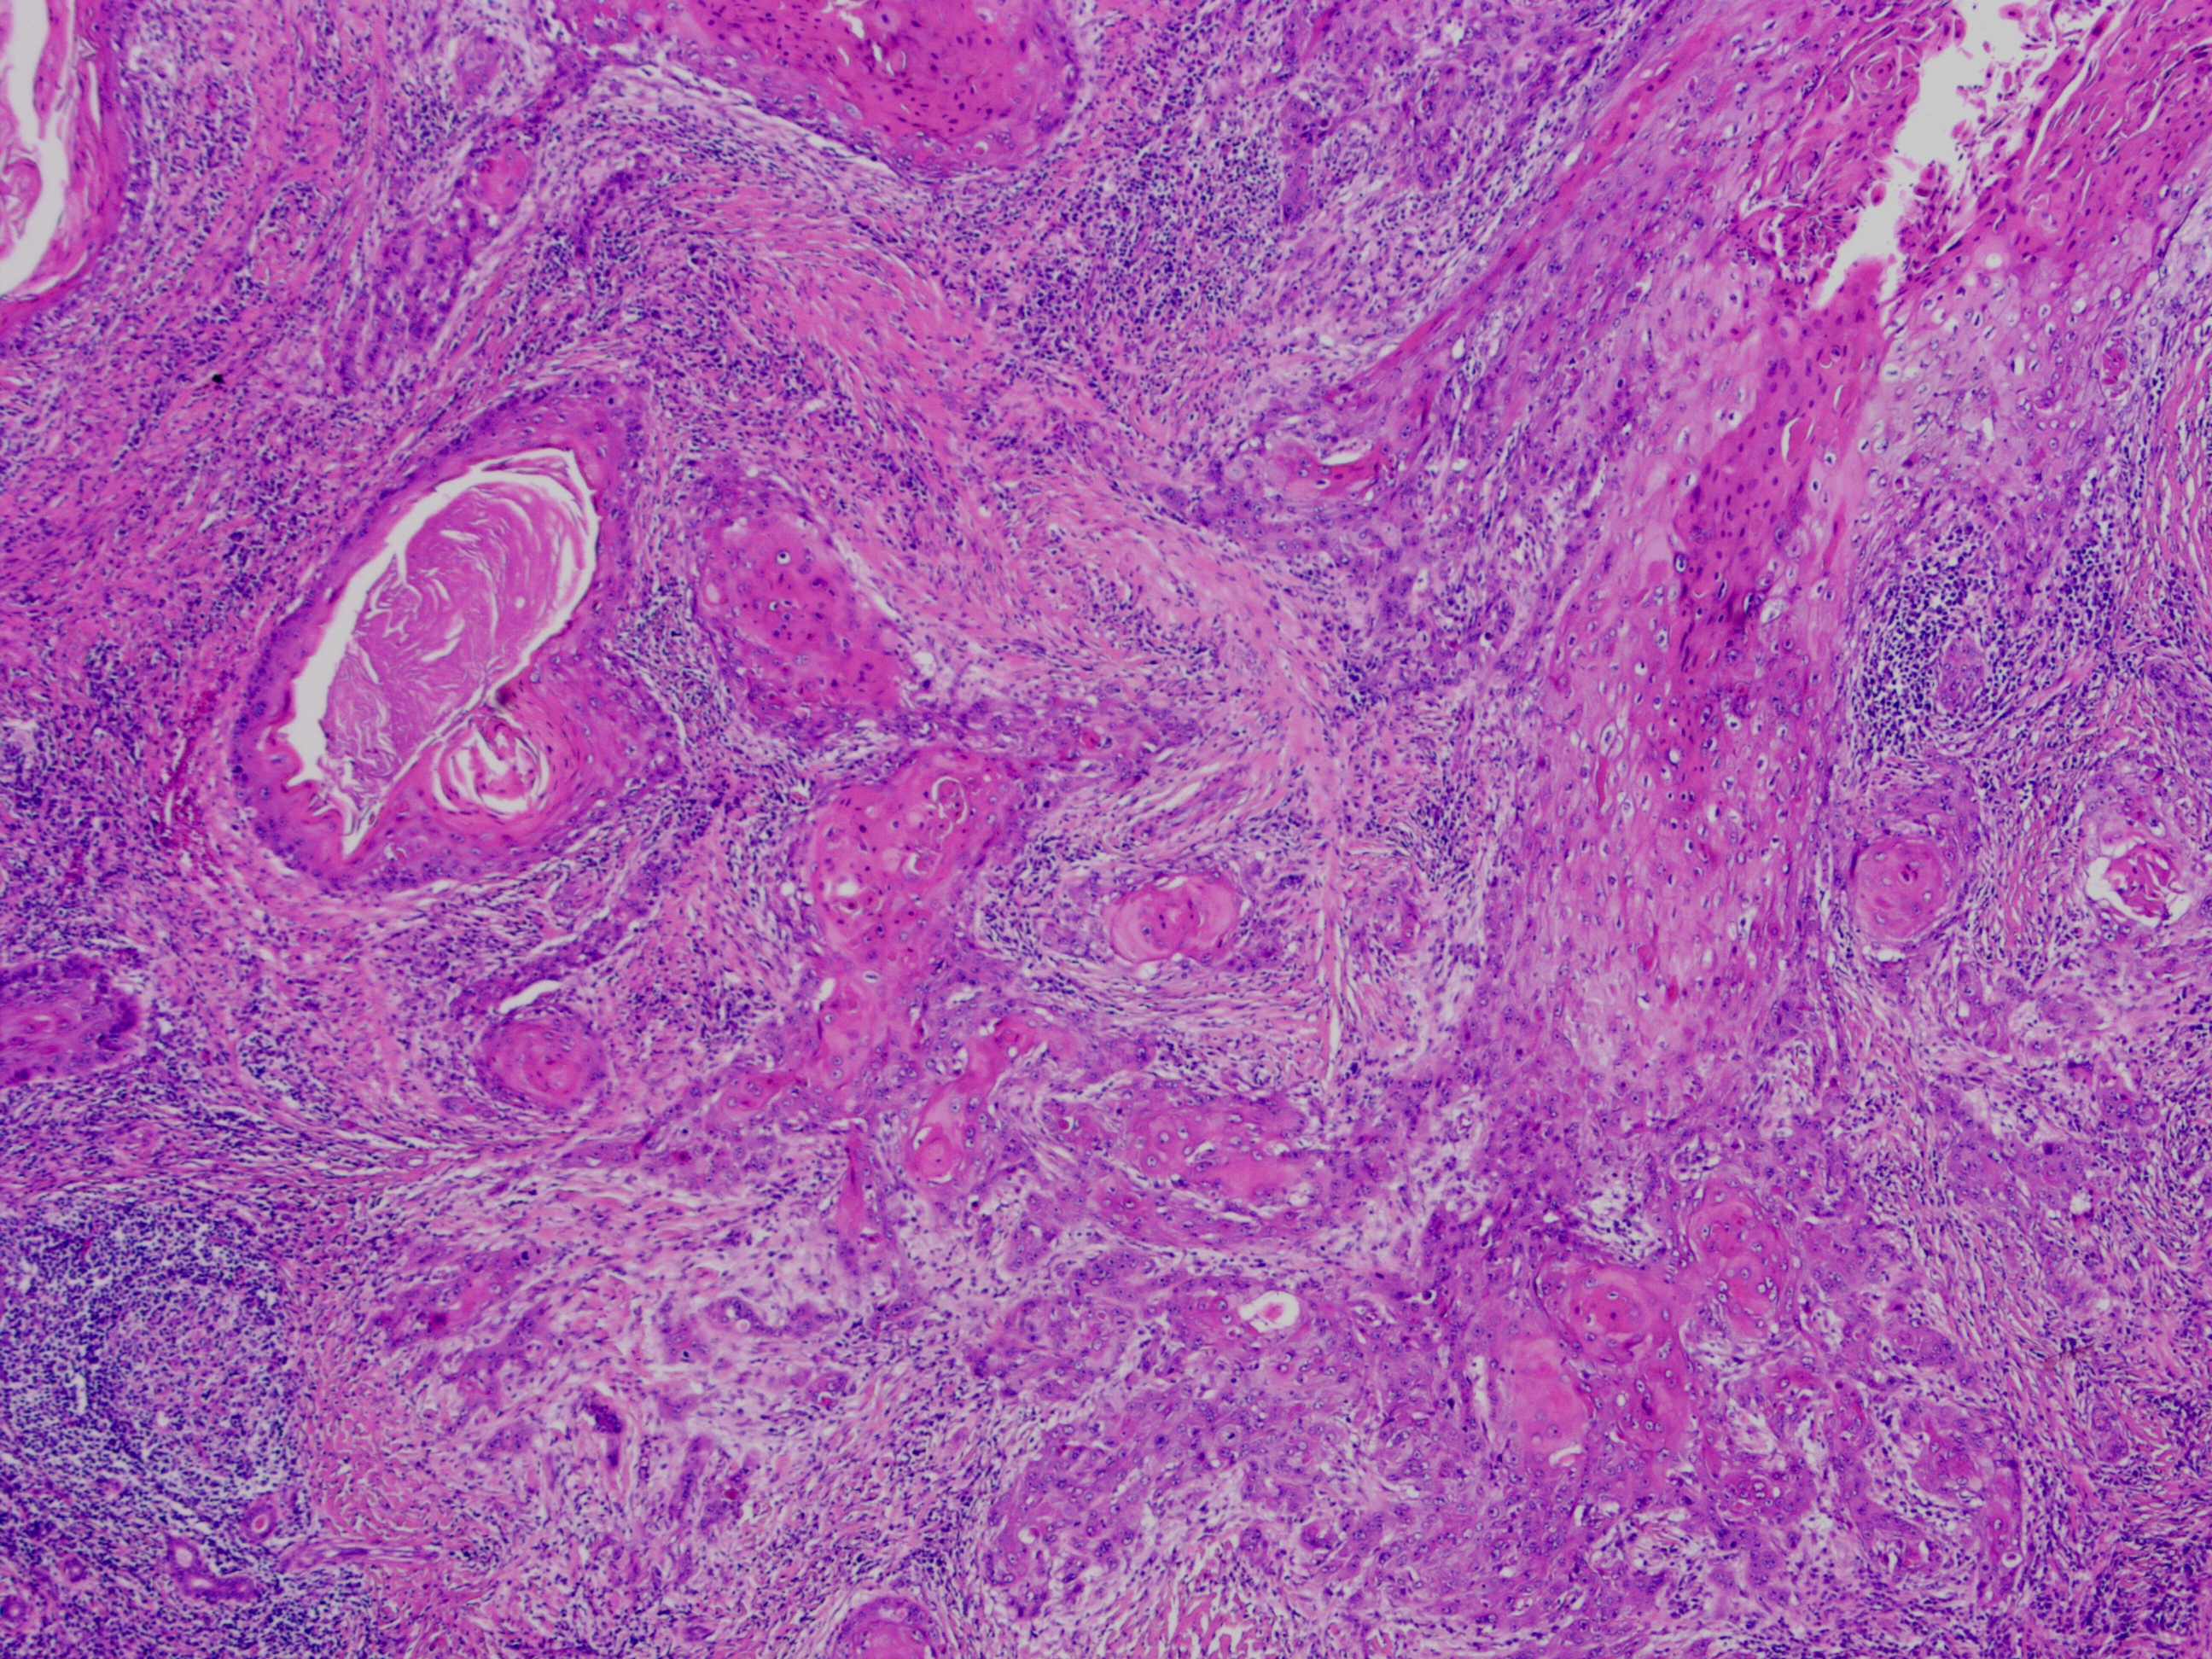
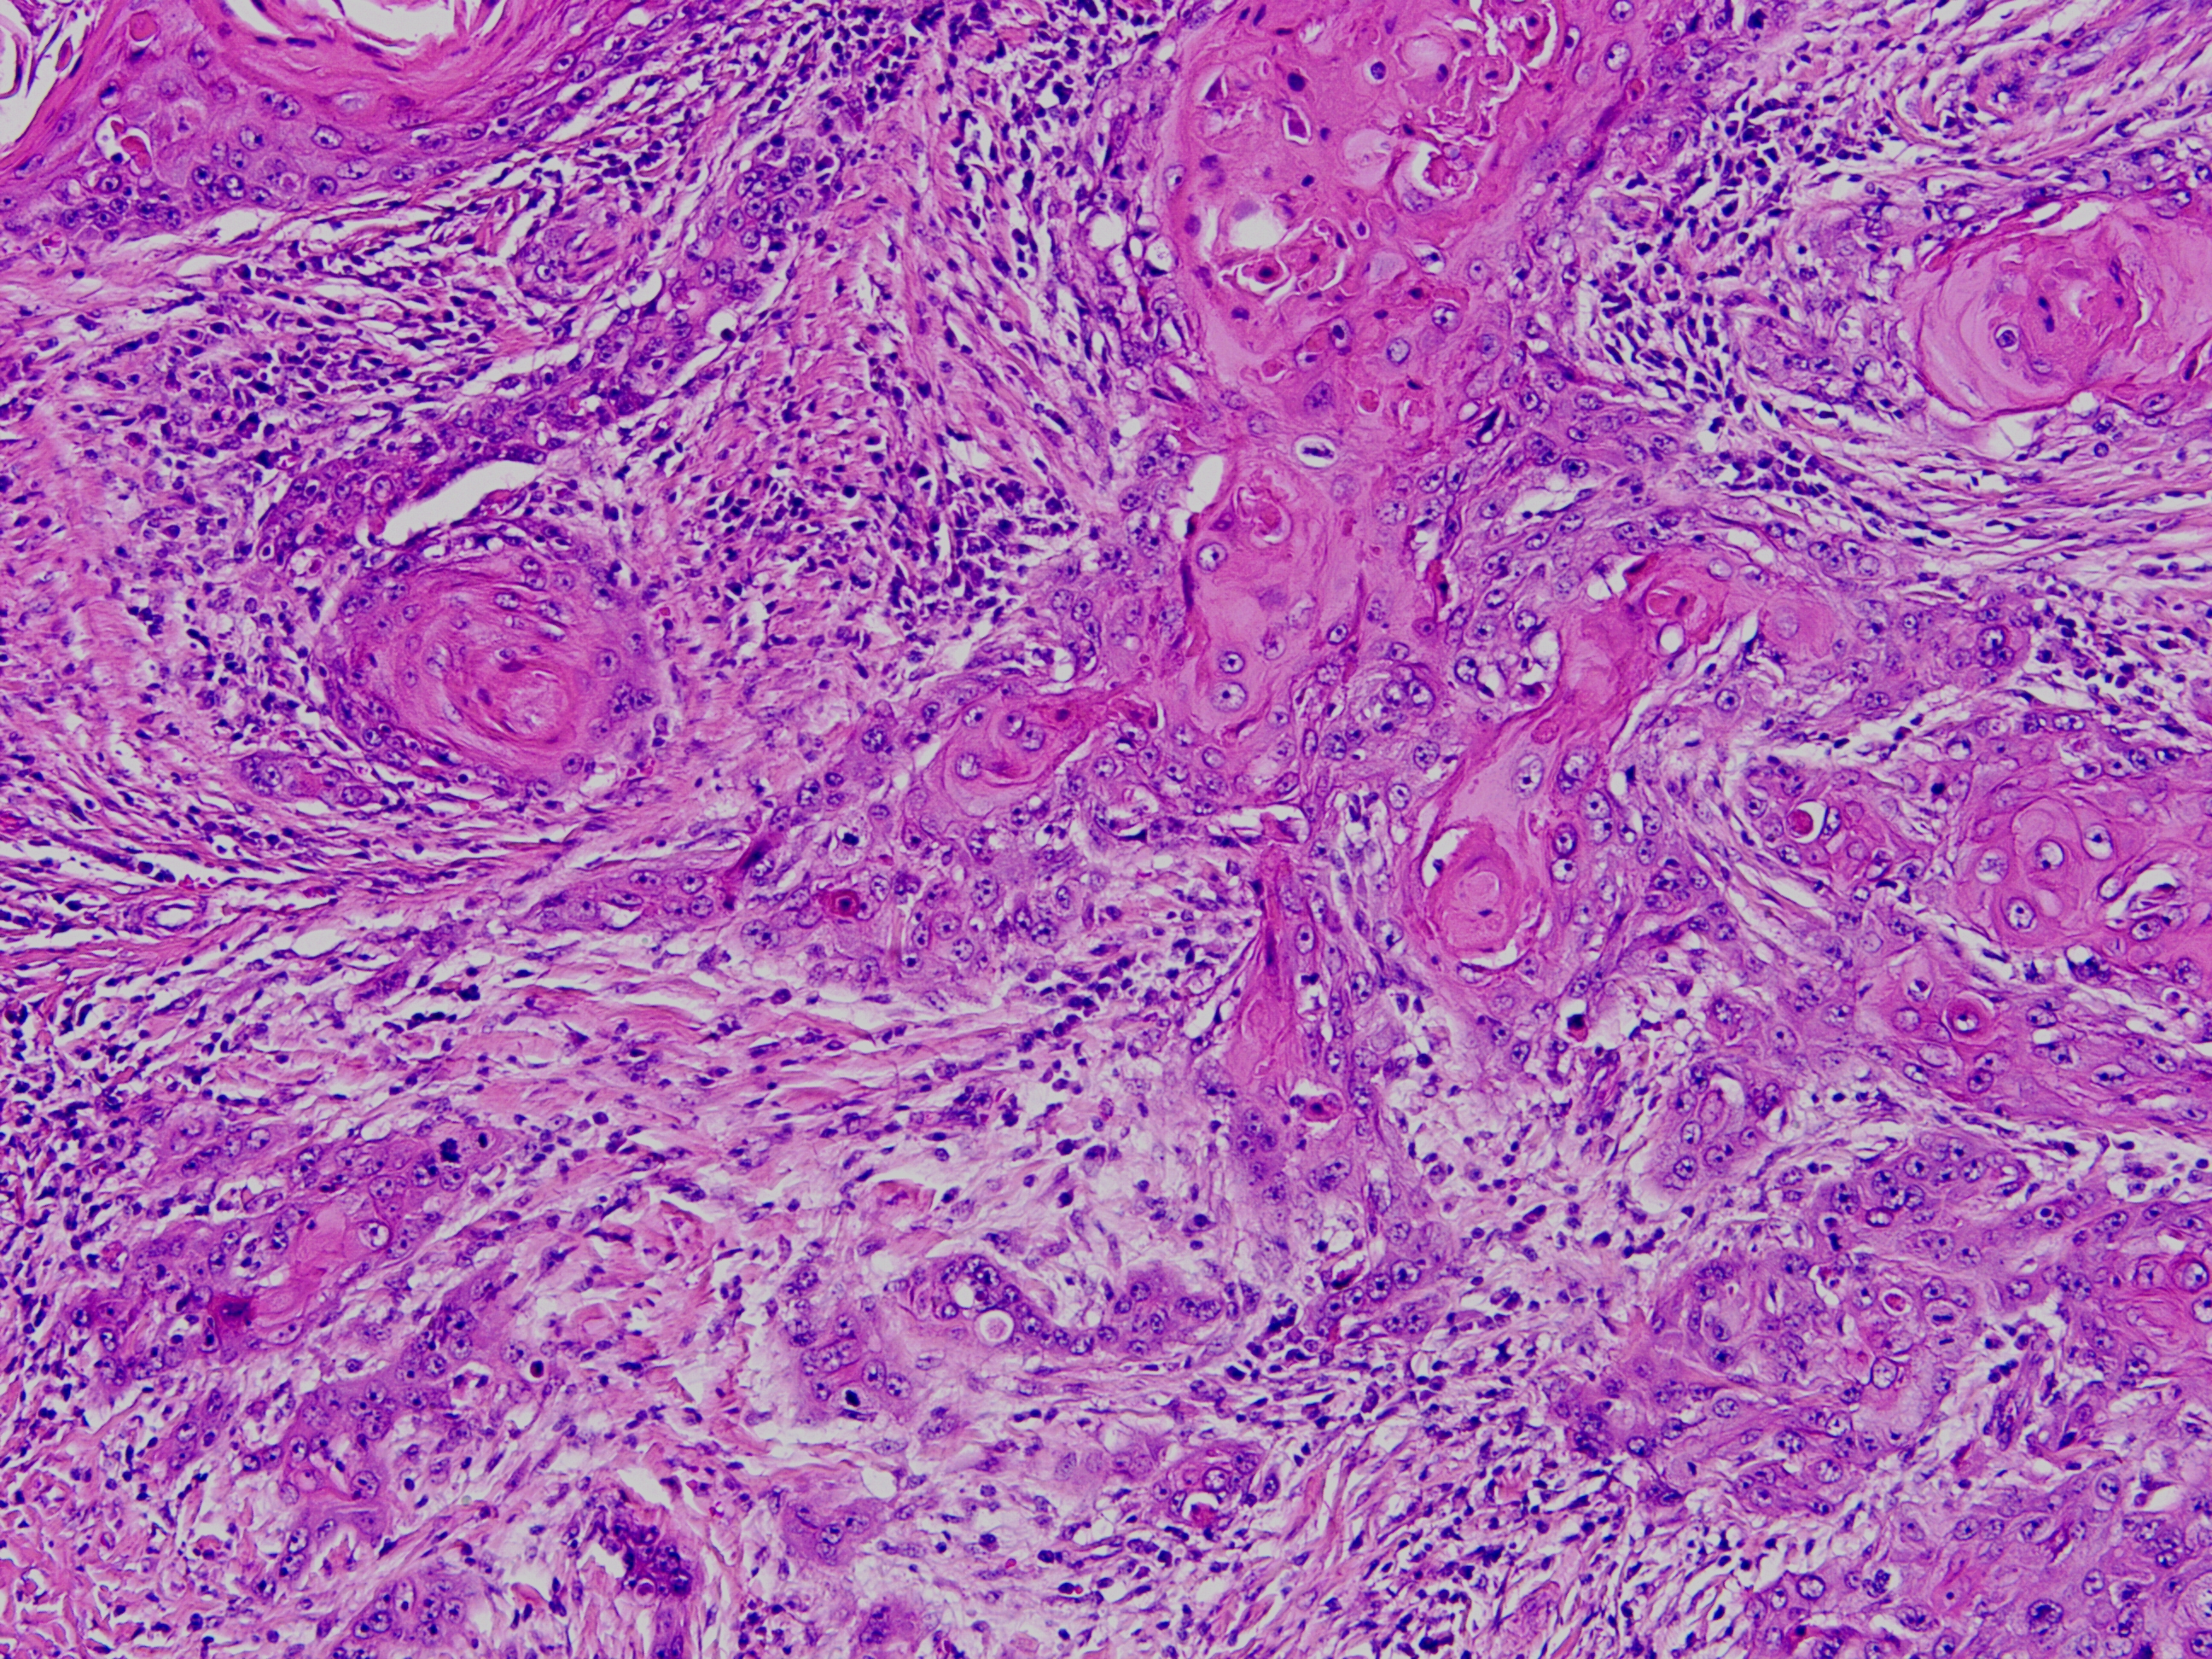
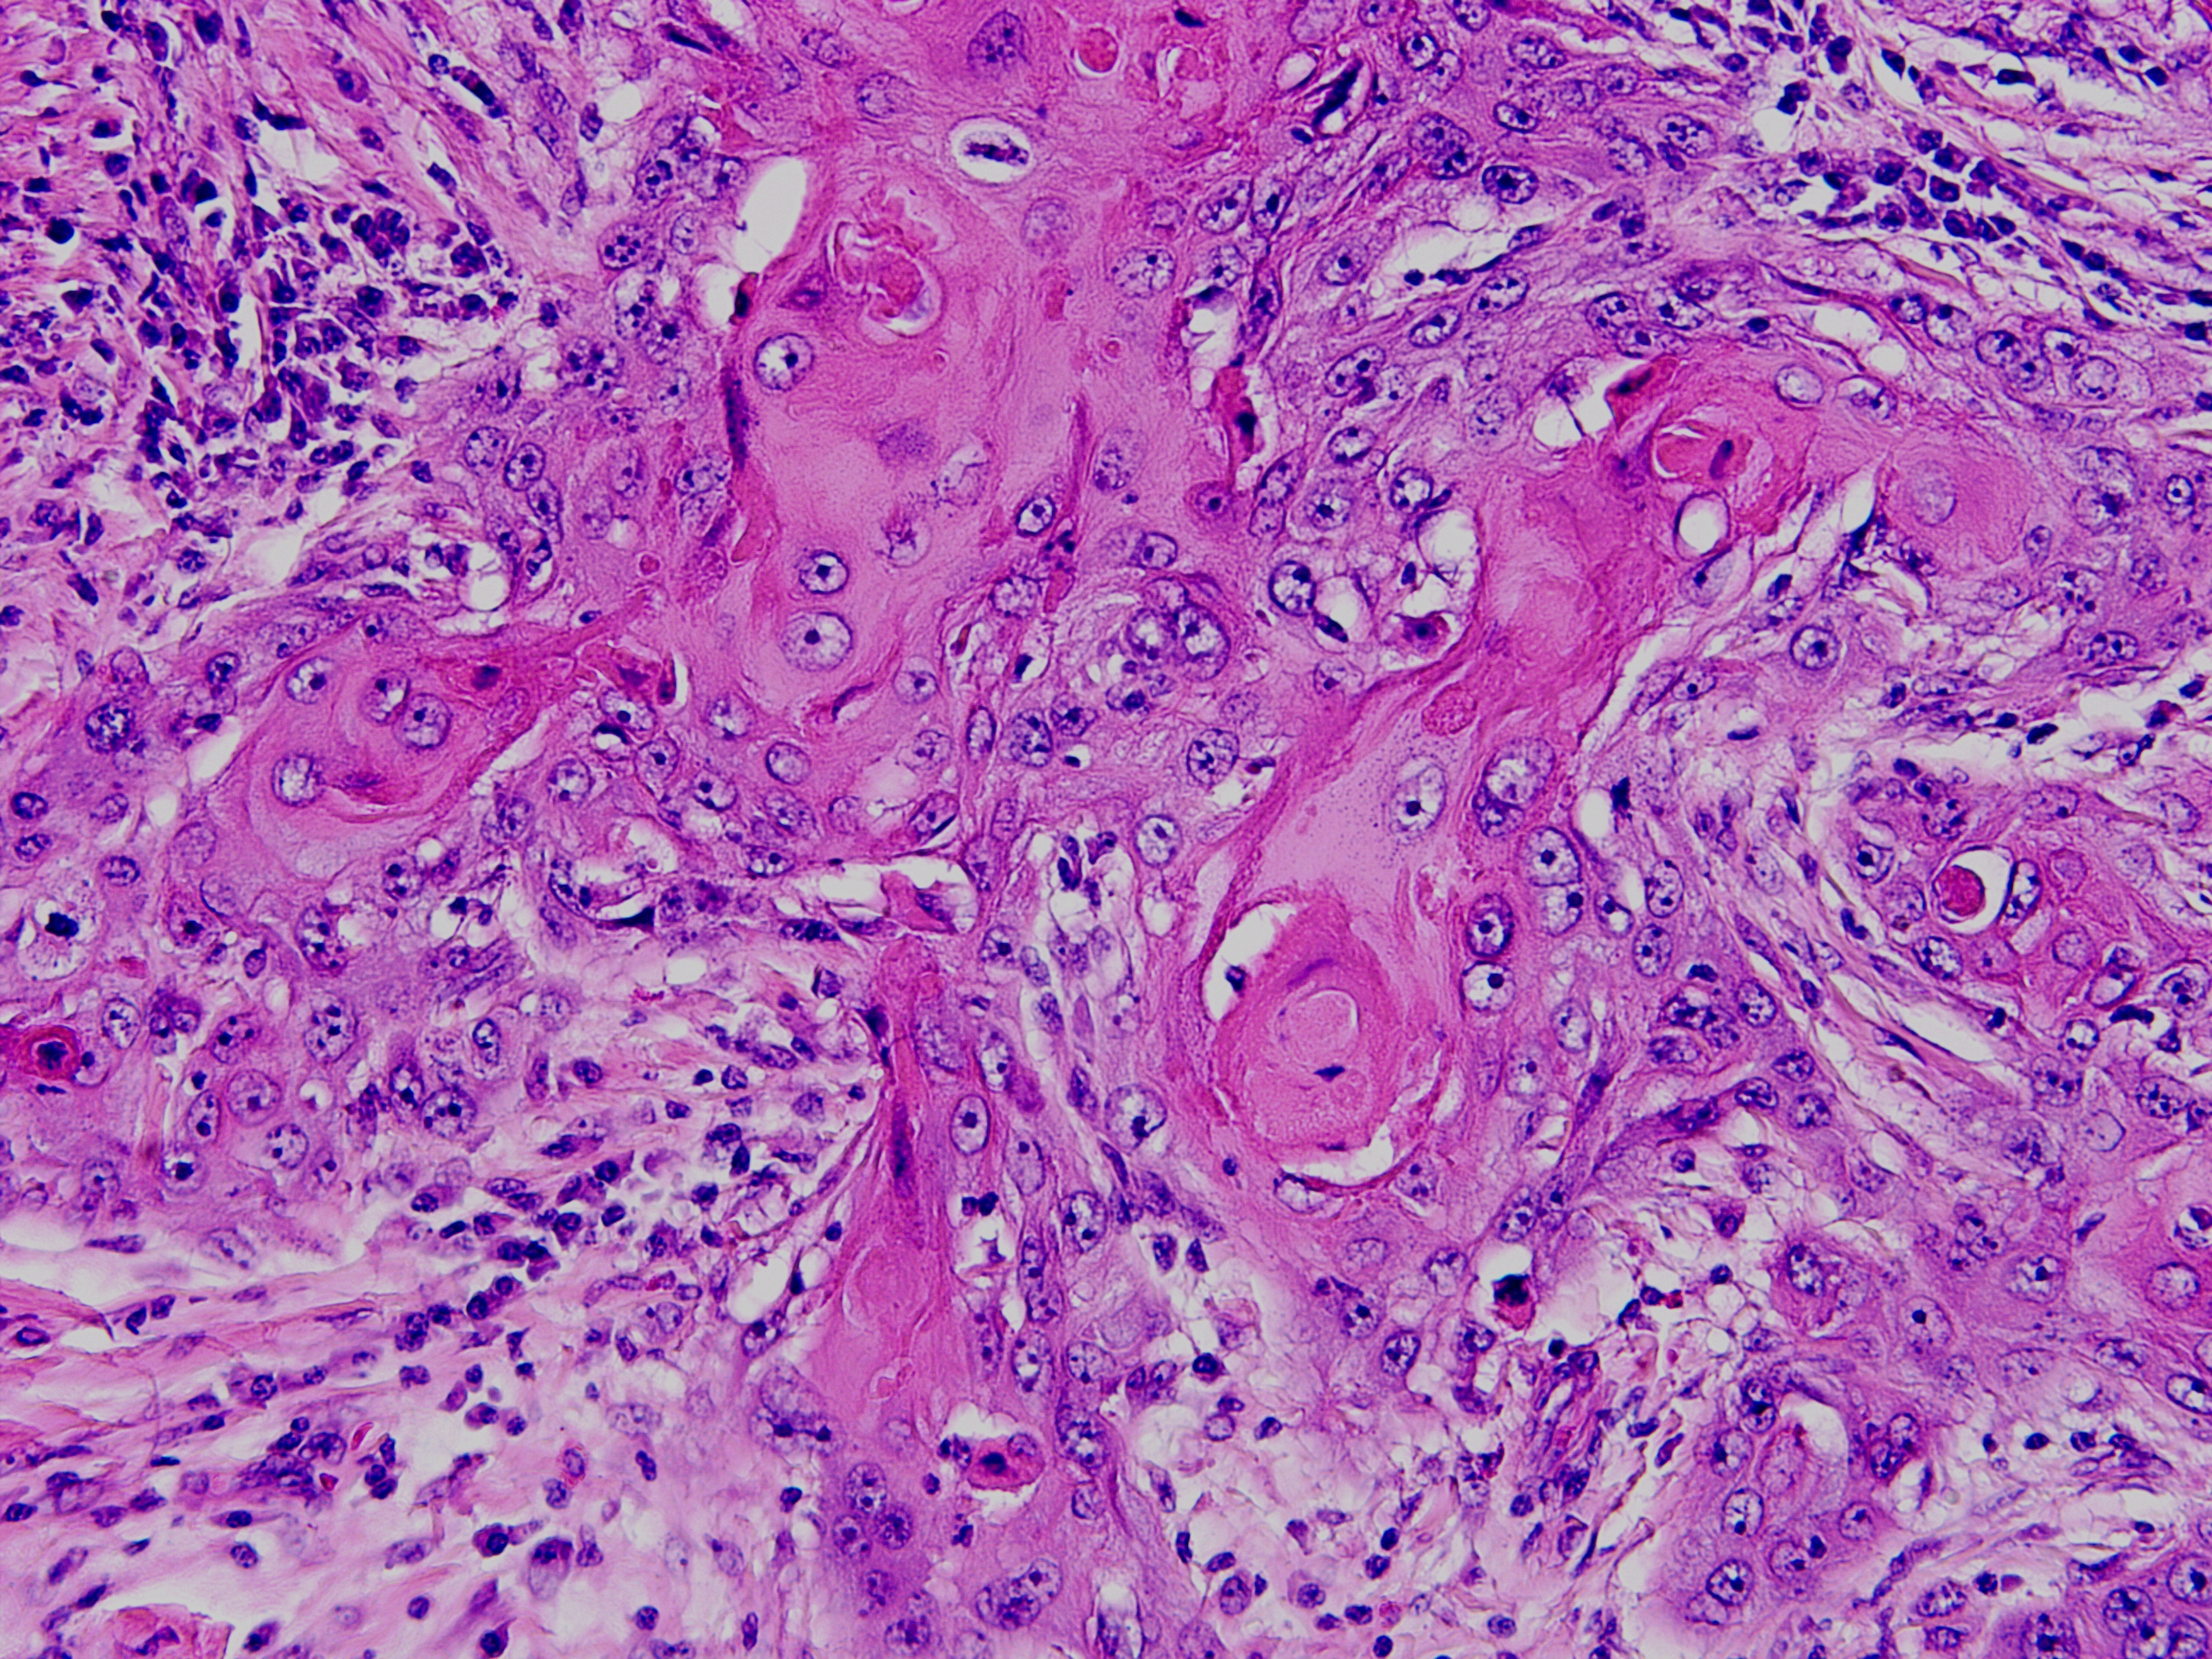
Hematoxylin and eosin section from the gingiva or jaw, with the core of the tumor photographed through the microscope at original magnifications of x40, x100 and x200, in that order.
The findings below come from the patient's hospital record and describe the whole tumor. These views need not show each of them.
The recorded diagnosis is squamous cell carcinoma (SCC), moderately differentiated. The patient's record lists lymph node metastasis. The record does not list vascular invasion or perineural invasion. The resection margin was clear of tumor.